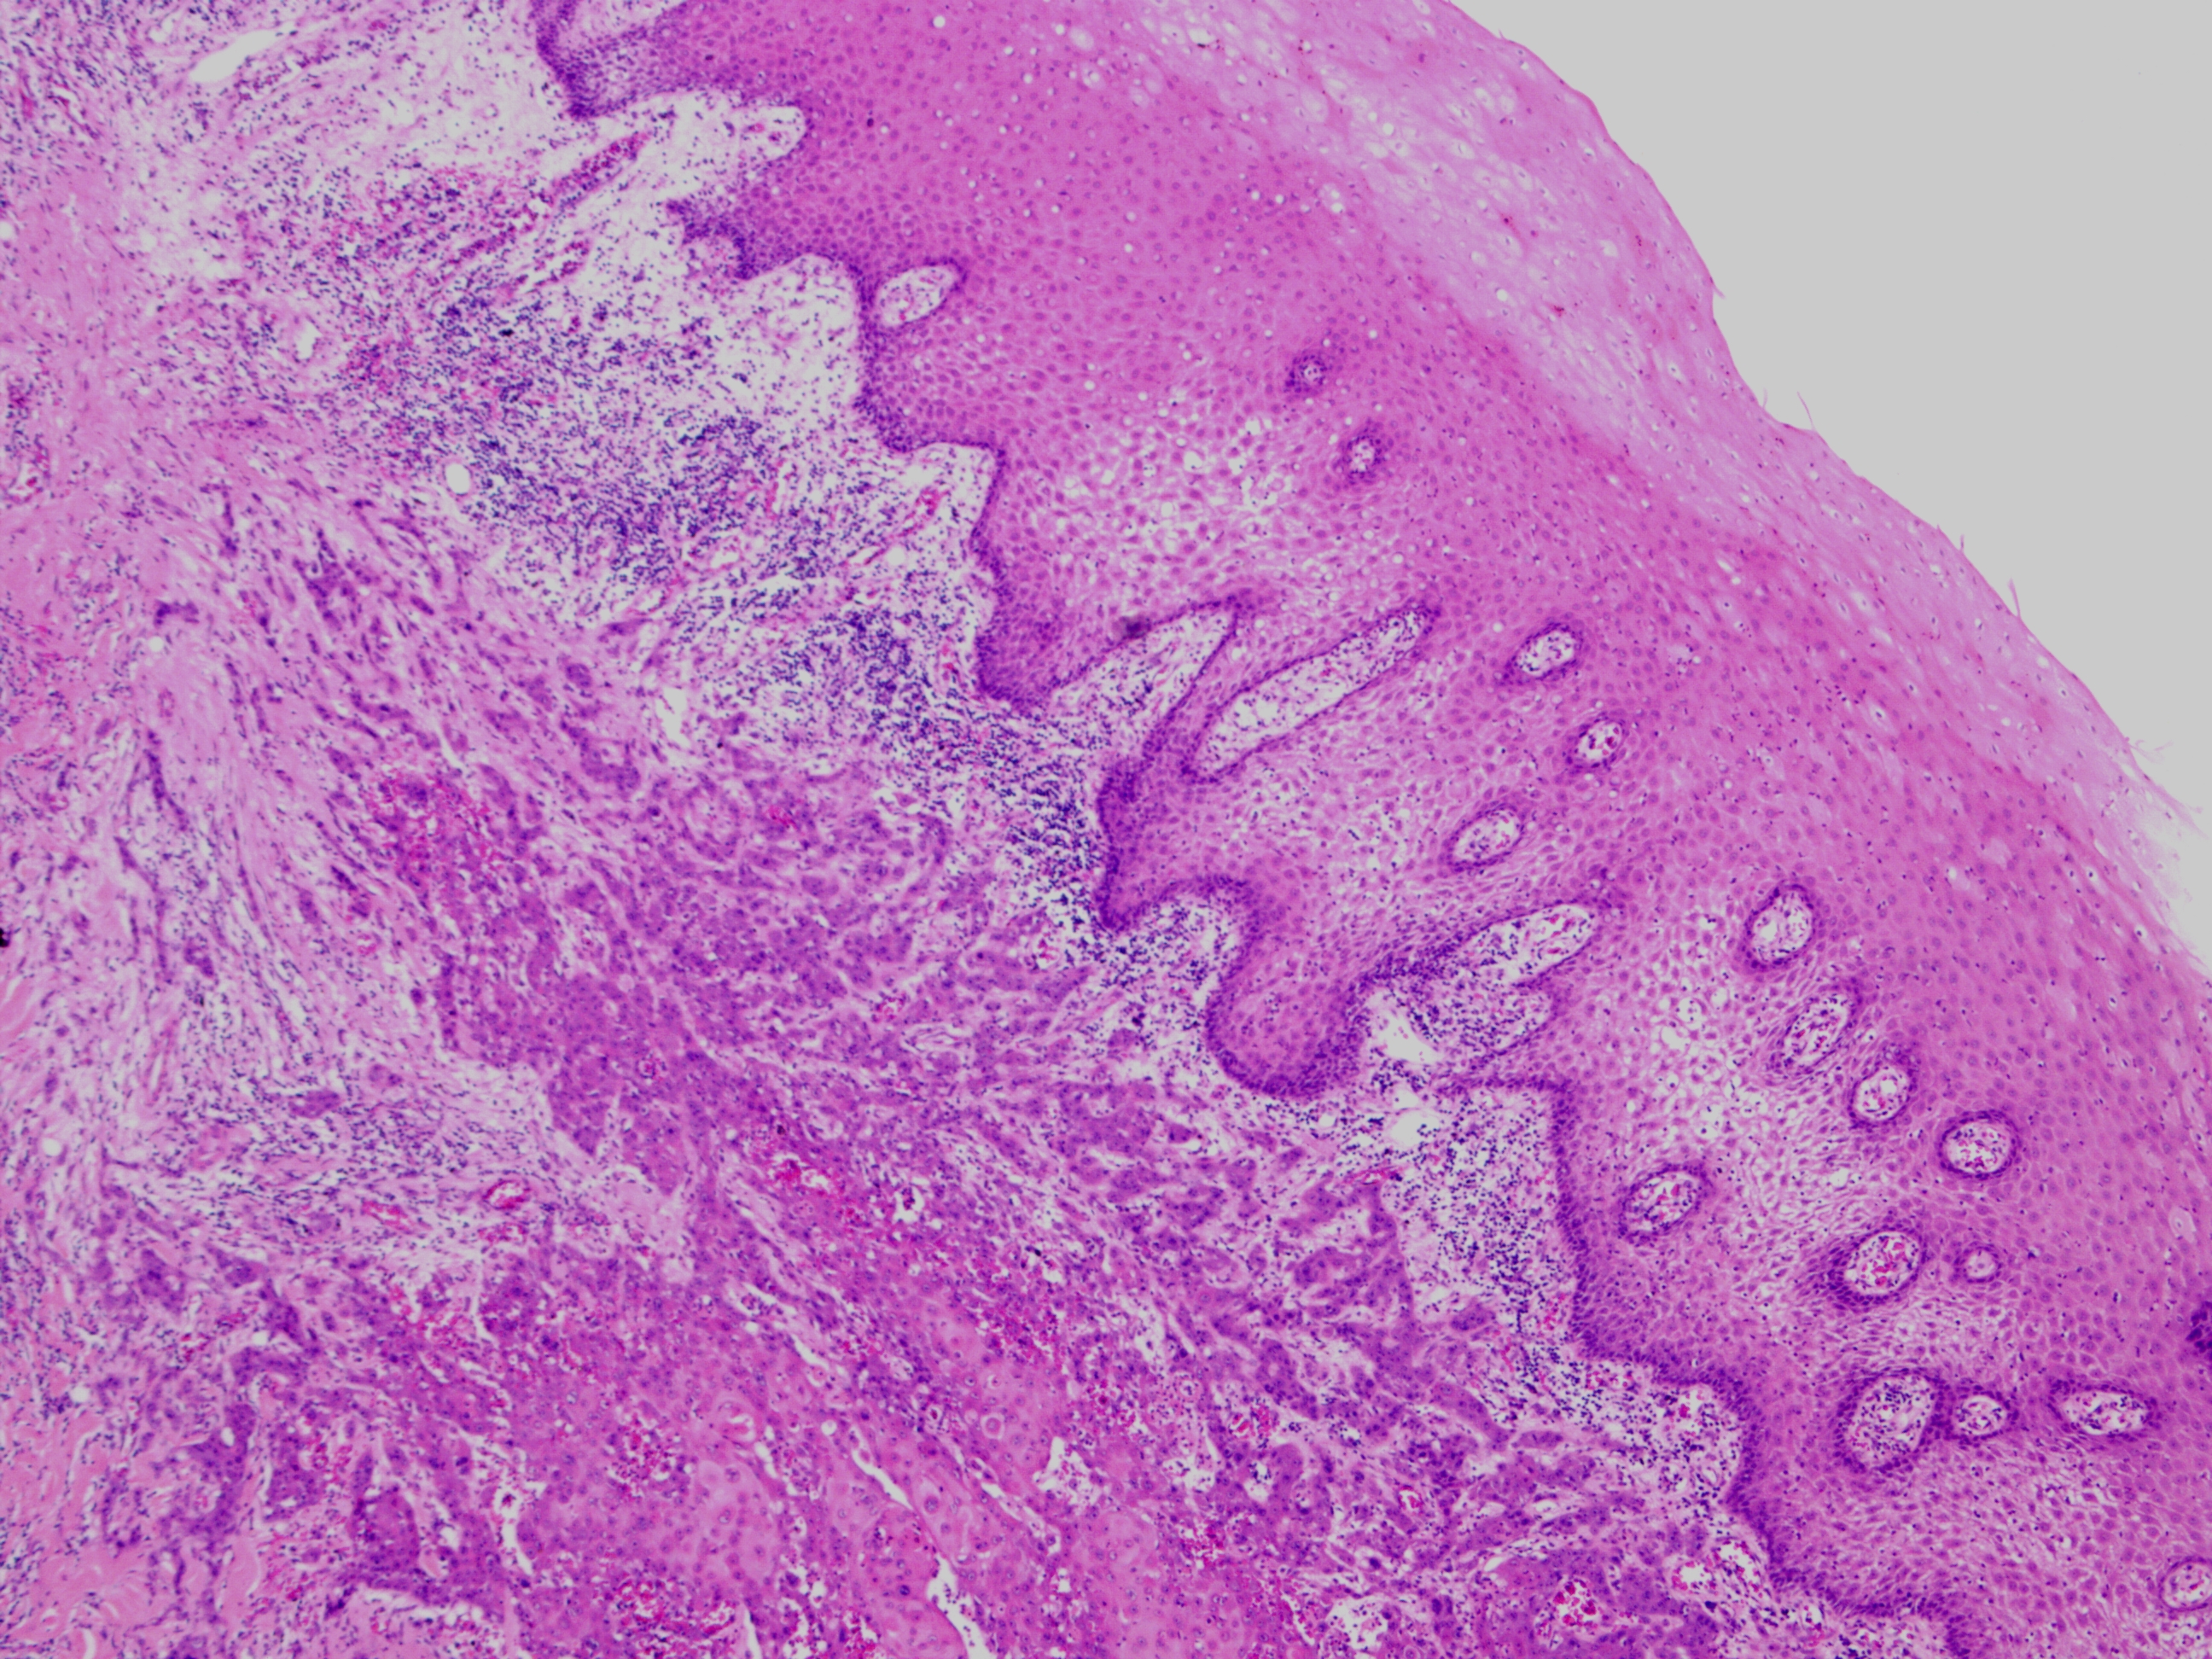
Above: original magnification ×40.
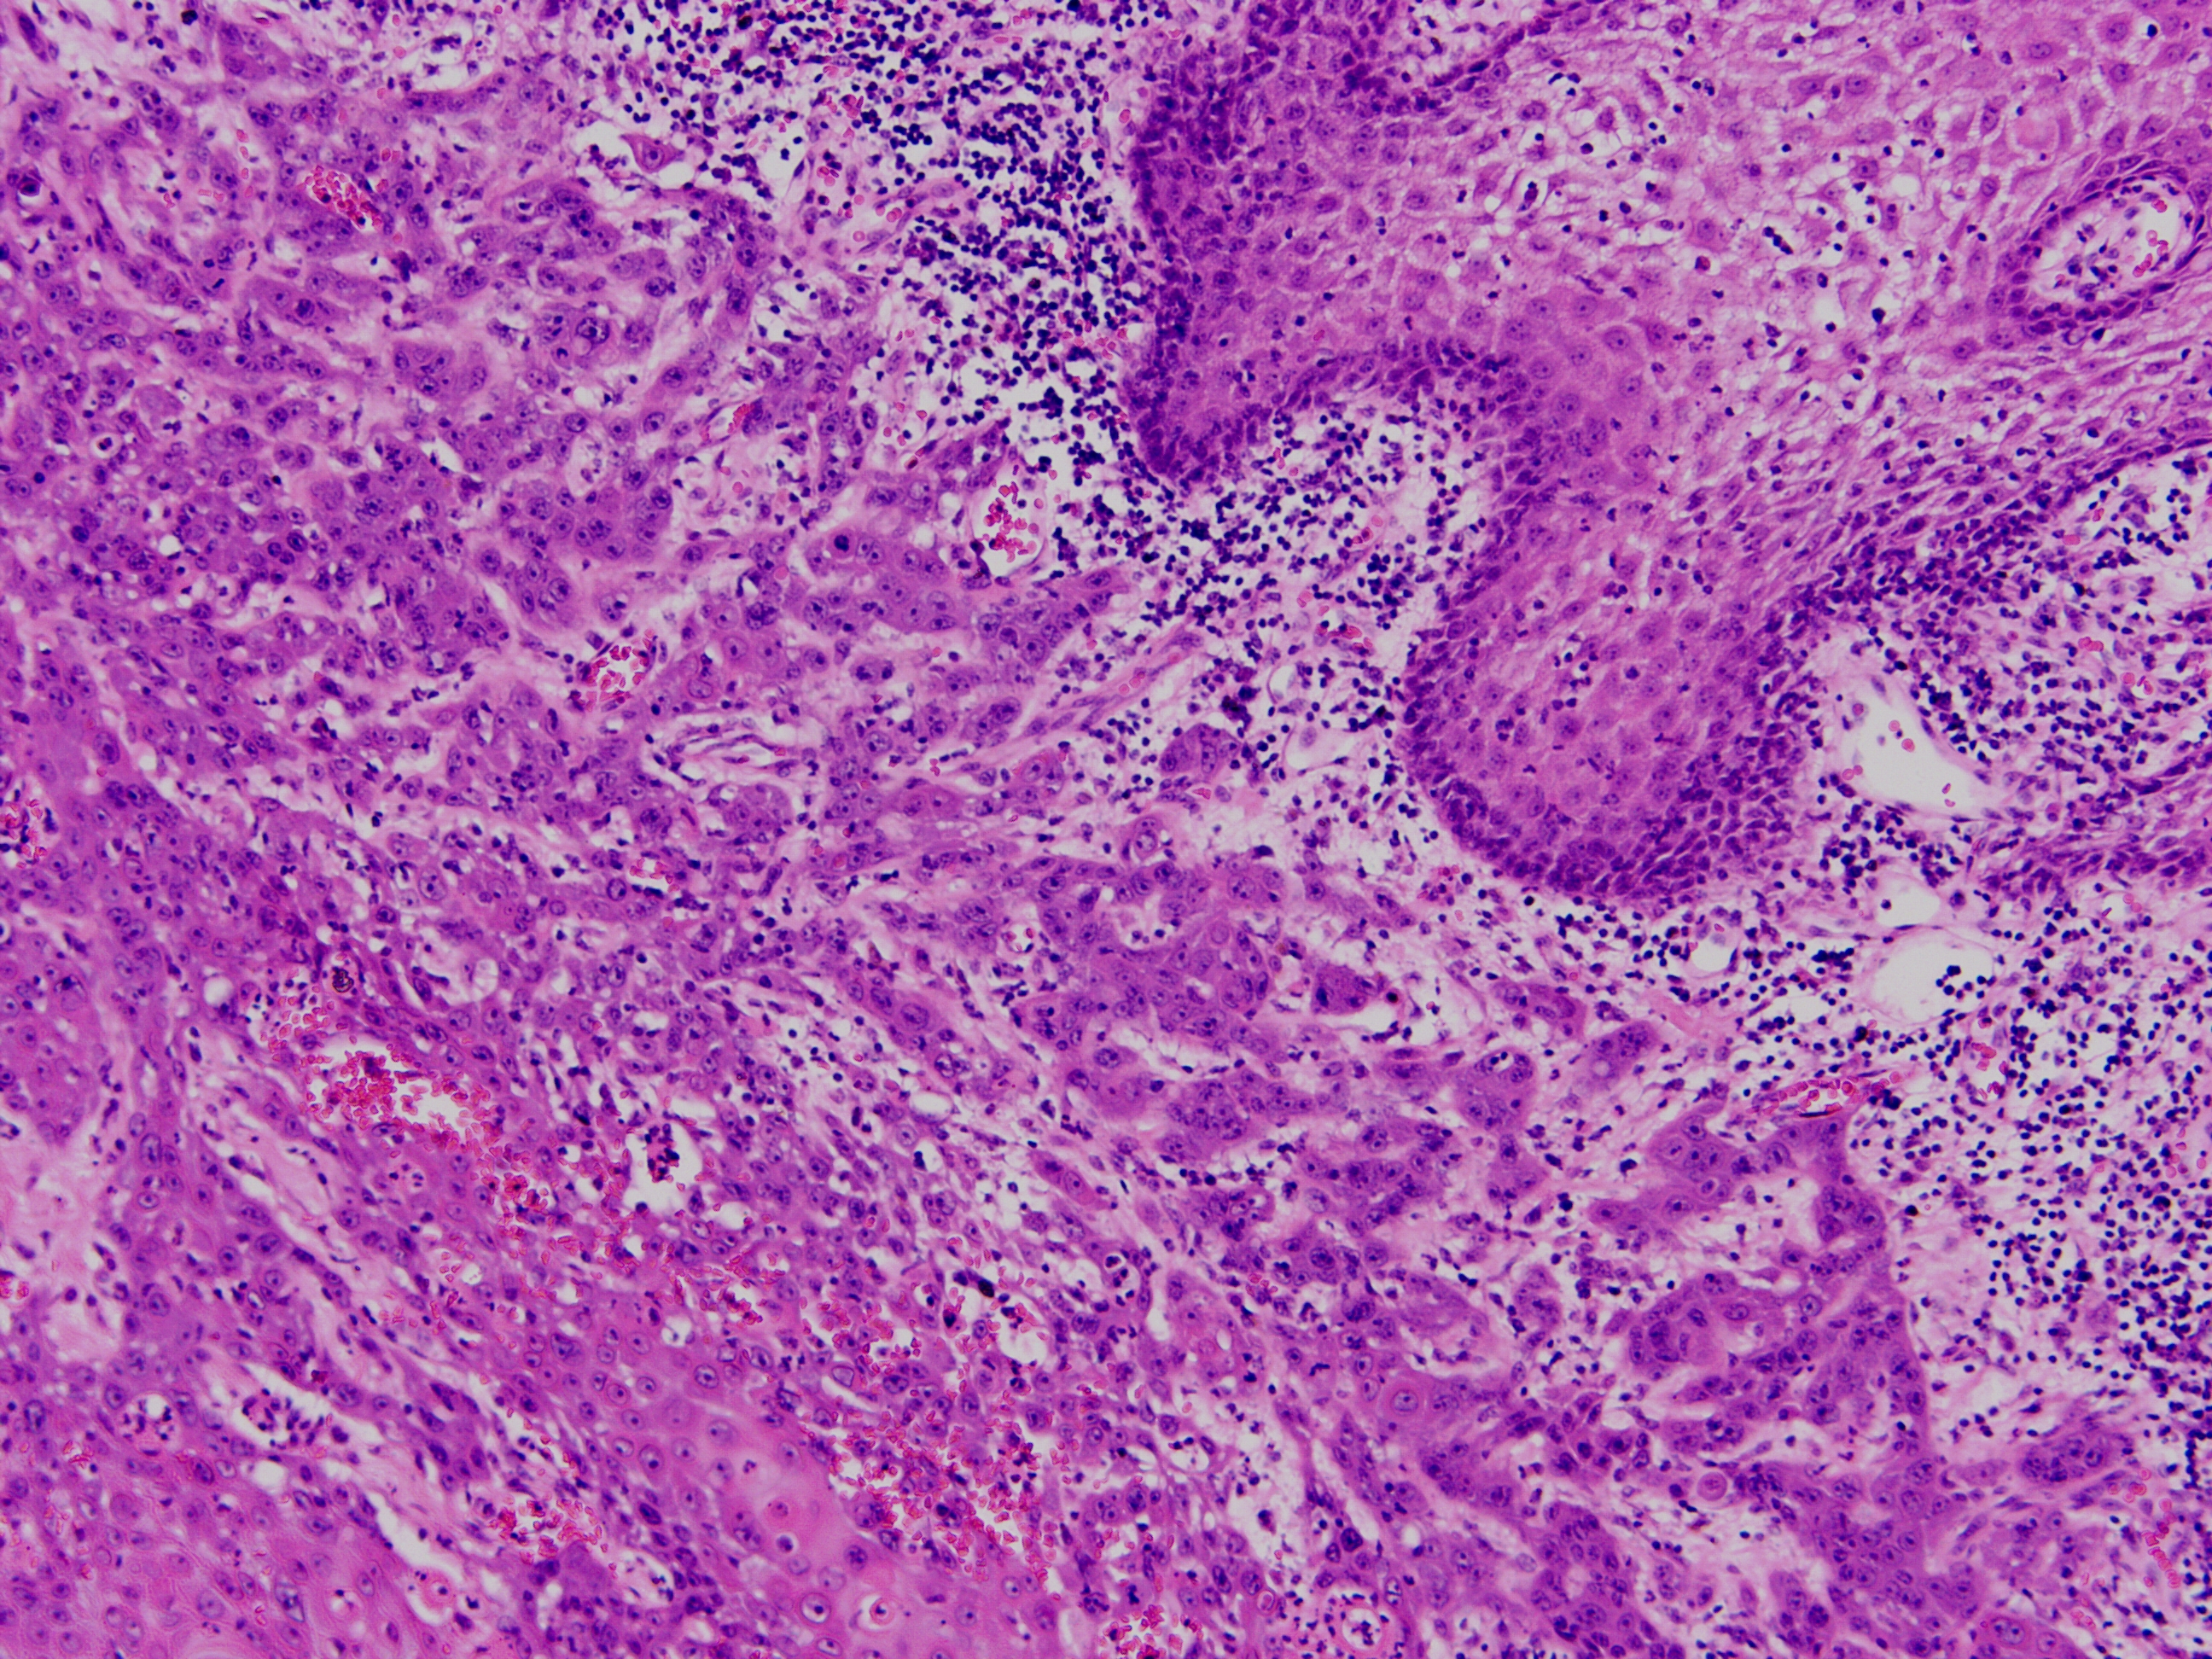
Above: original magnification ×100.
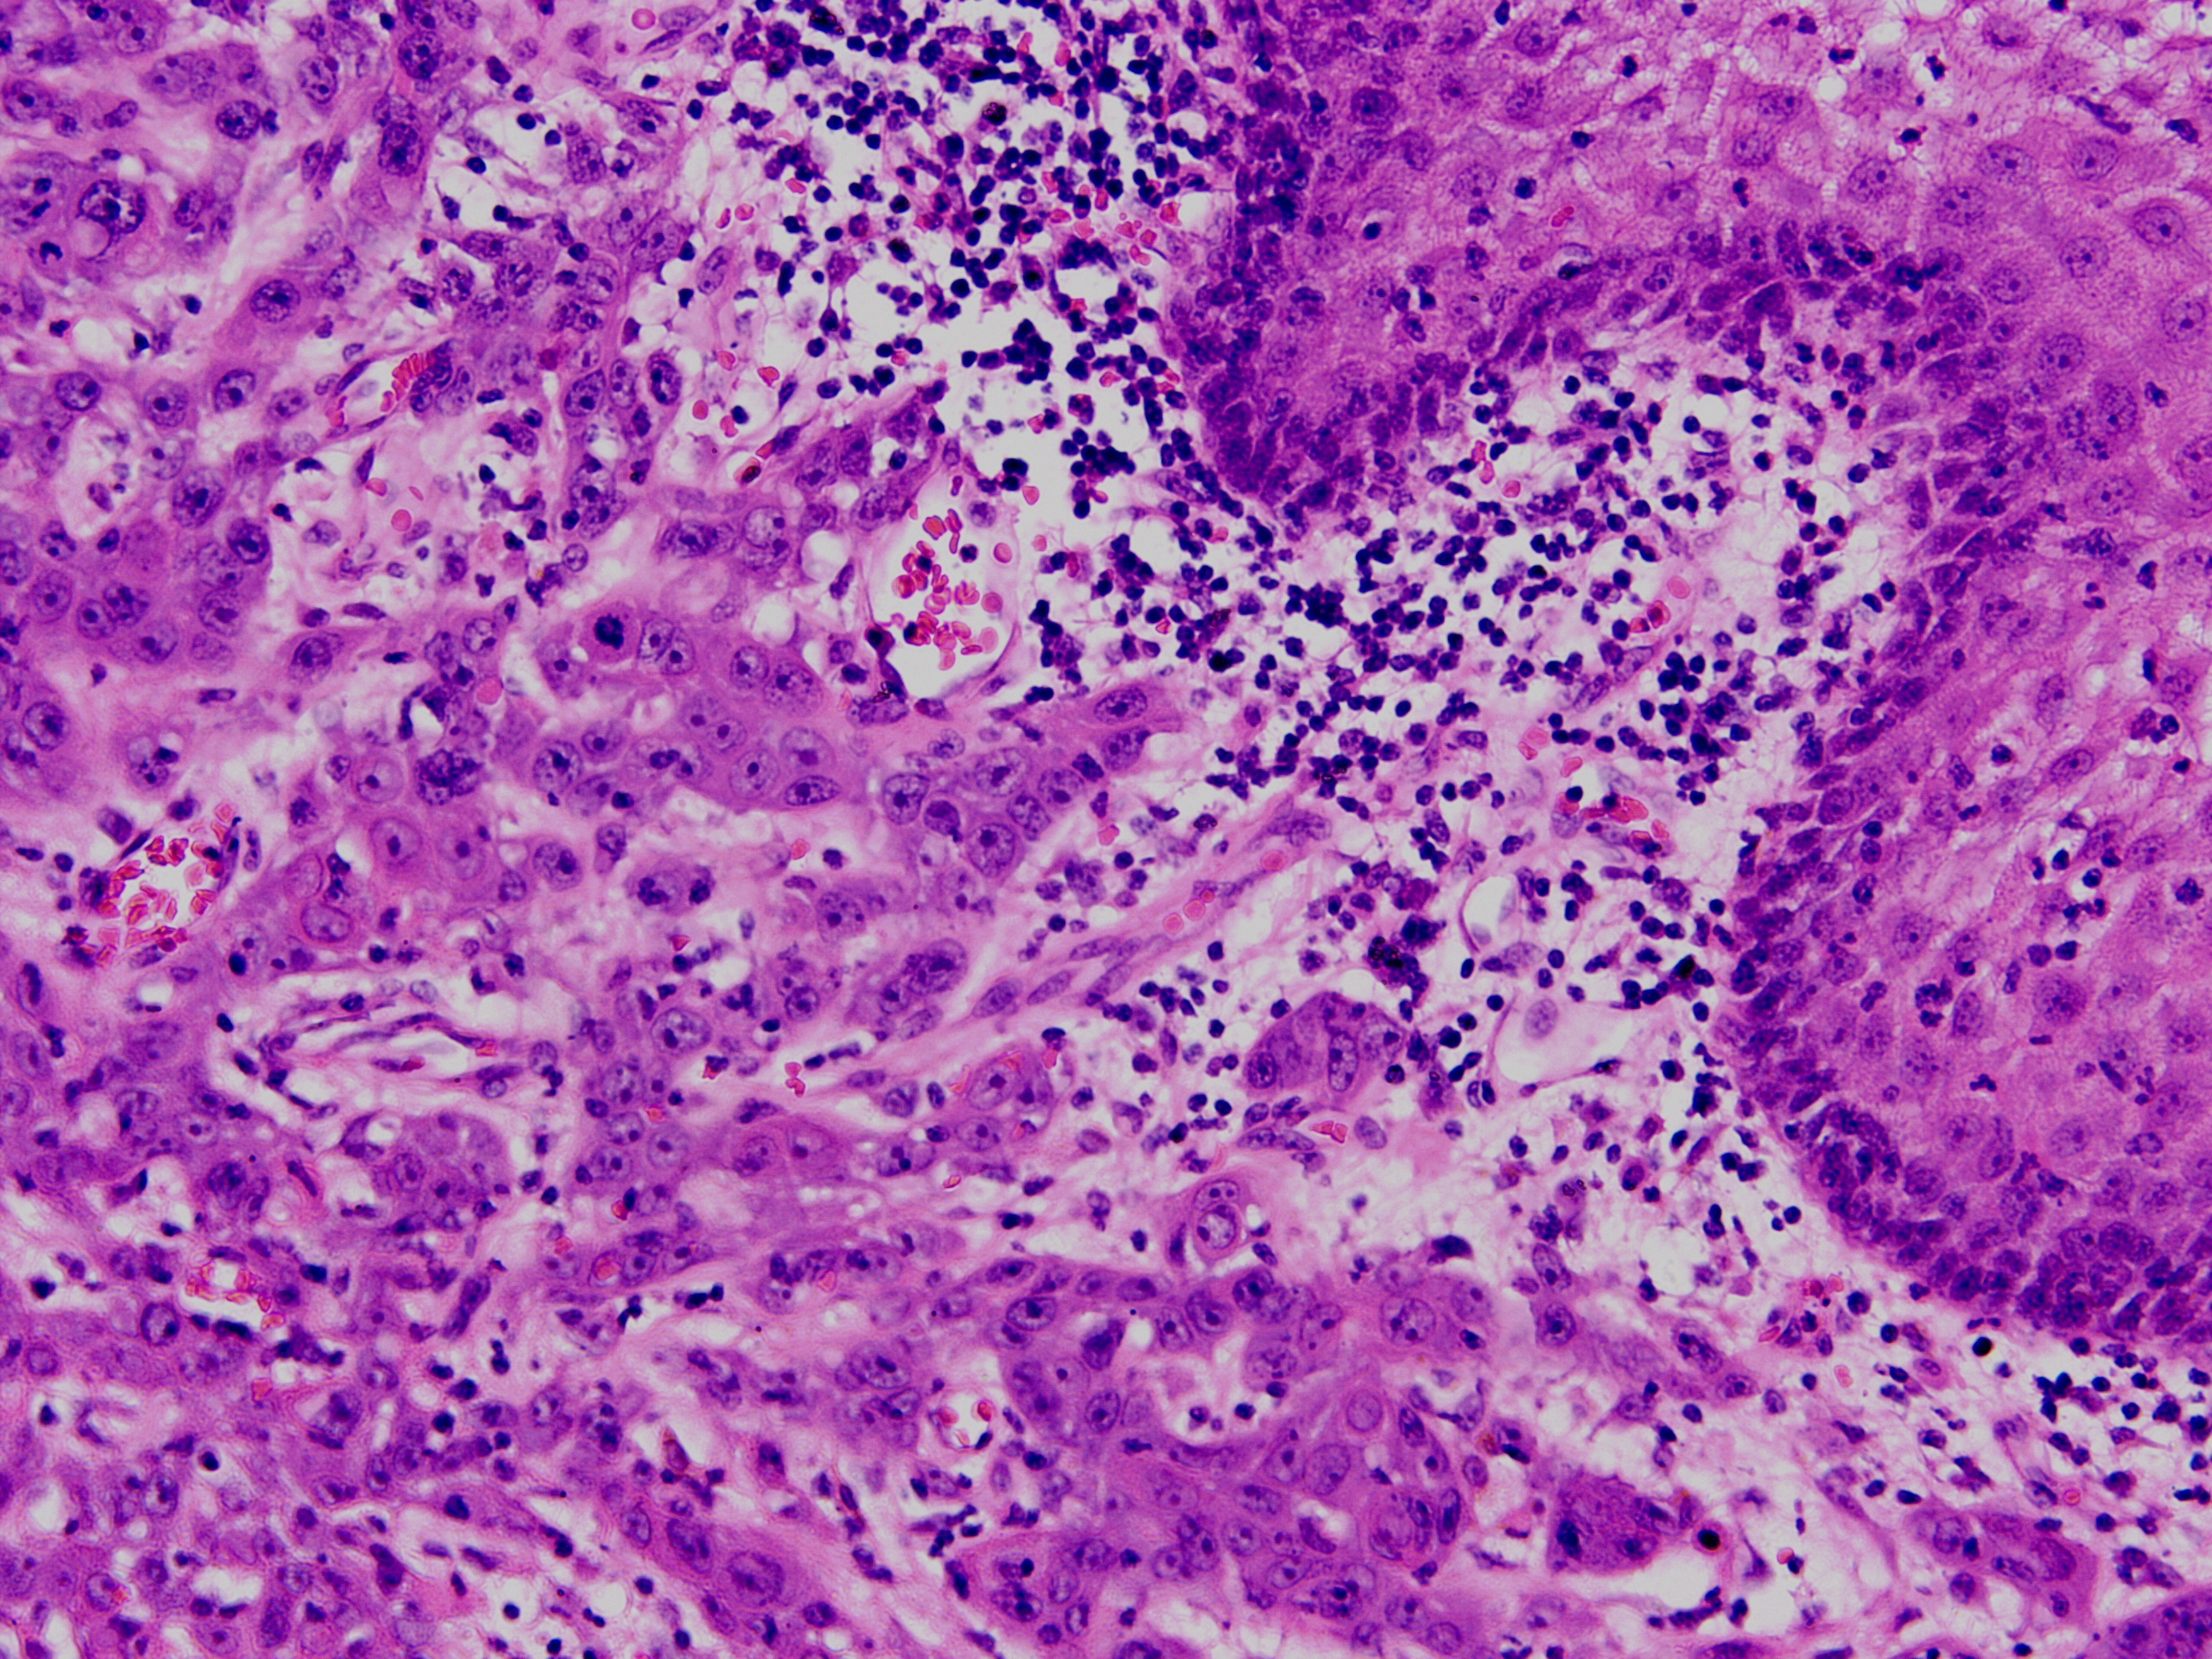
Above: original magnification ×200.
Hematoxylin and eosin section from the buccal mucosa, with the tumor photographed through the microscope.
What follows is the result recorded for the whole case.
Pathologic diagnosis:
Moderately differentiated oral squamous cell carcinoma.